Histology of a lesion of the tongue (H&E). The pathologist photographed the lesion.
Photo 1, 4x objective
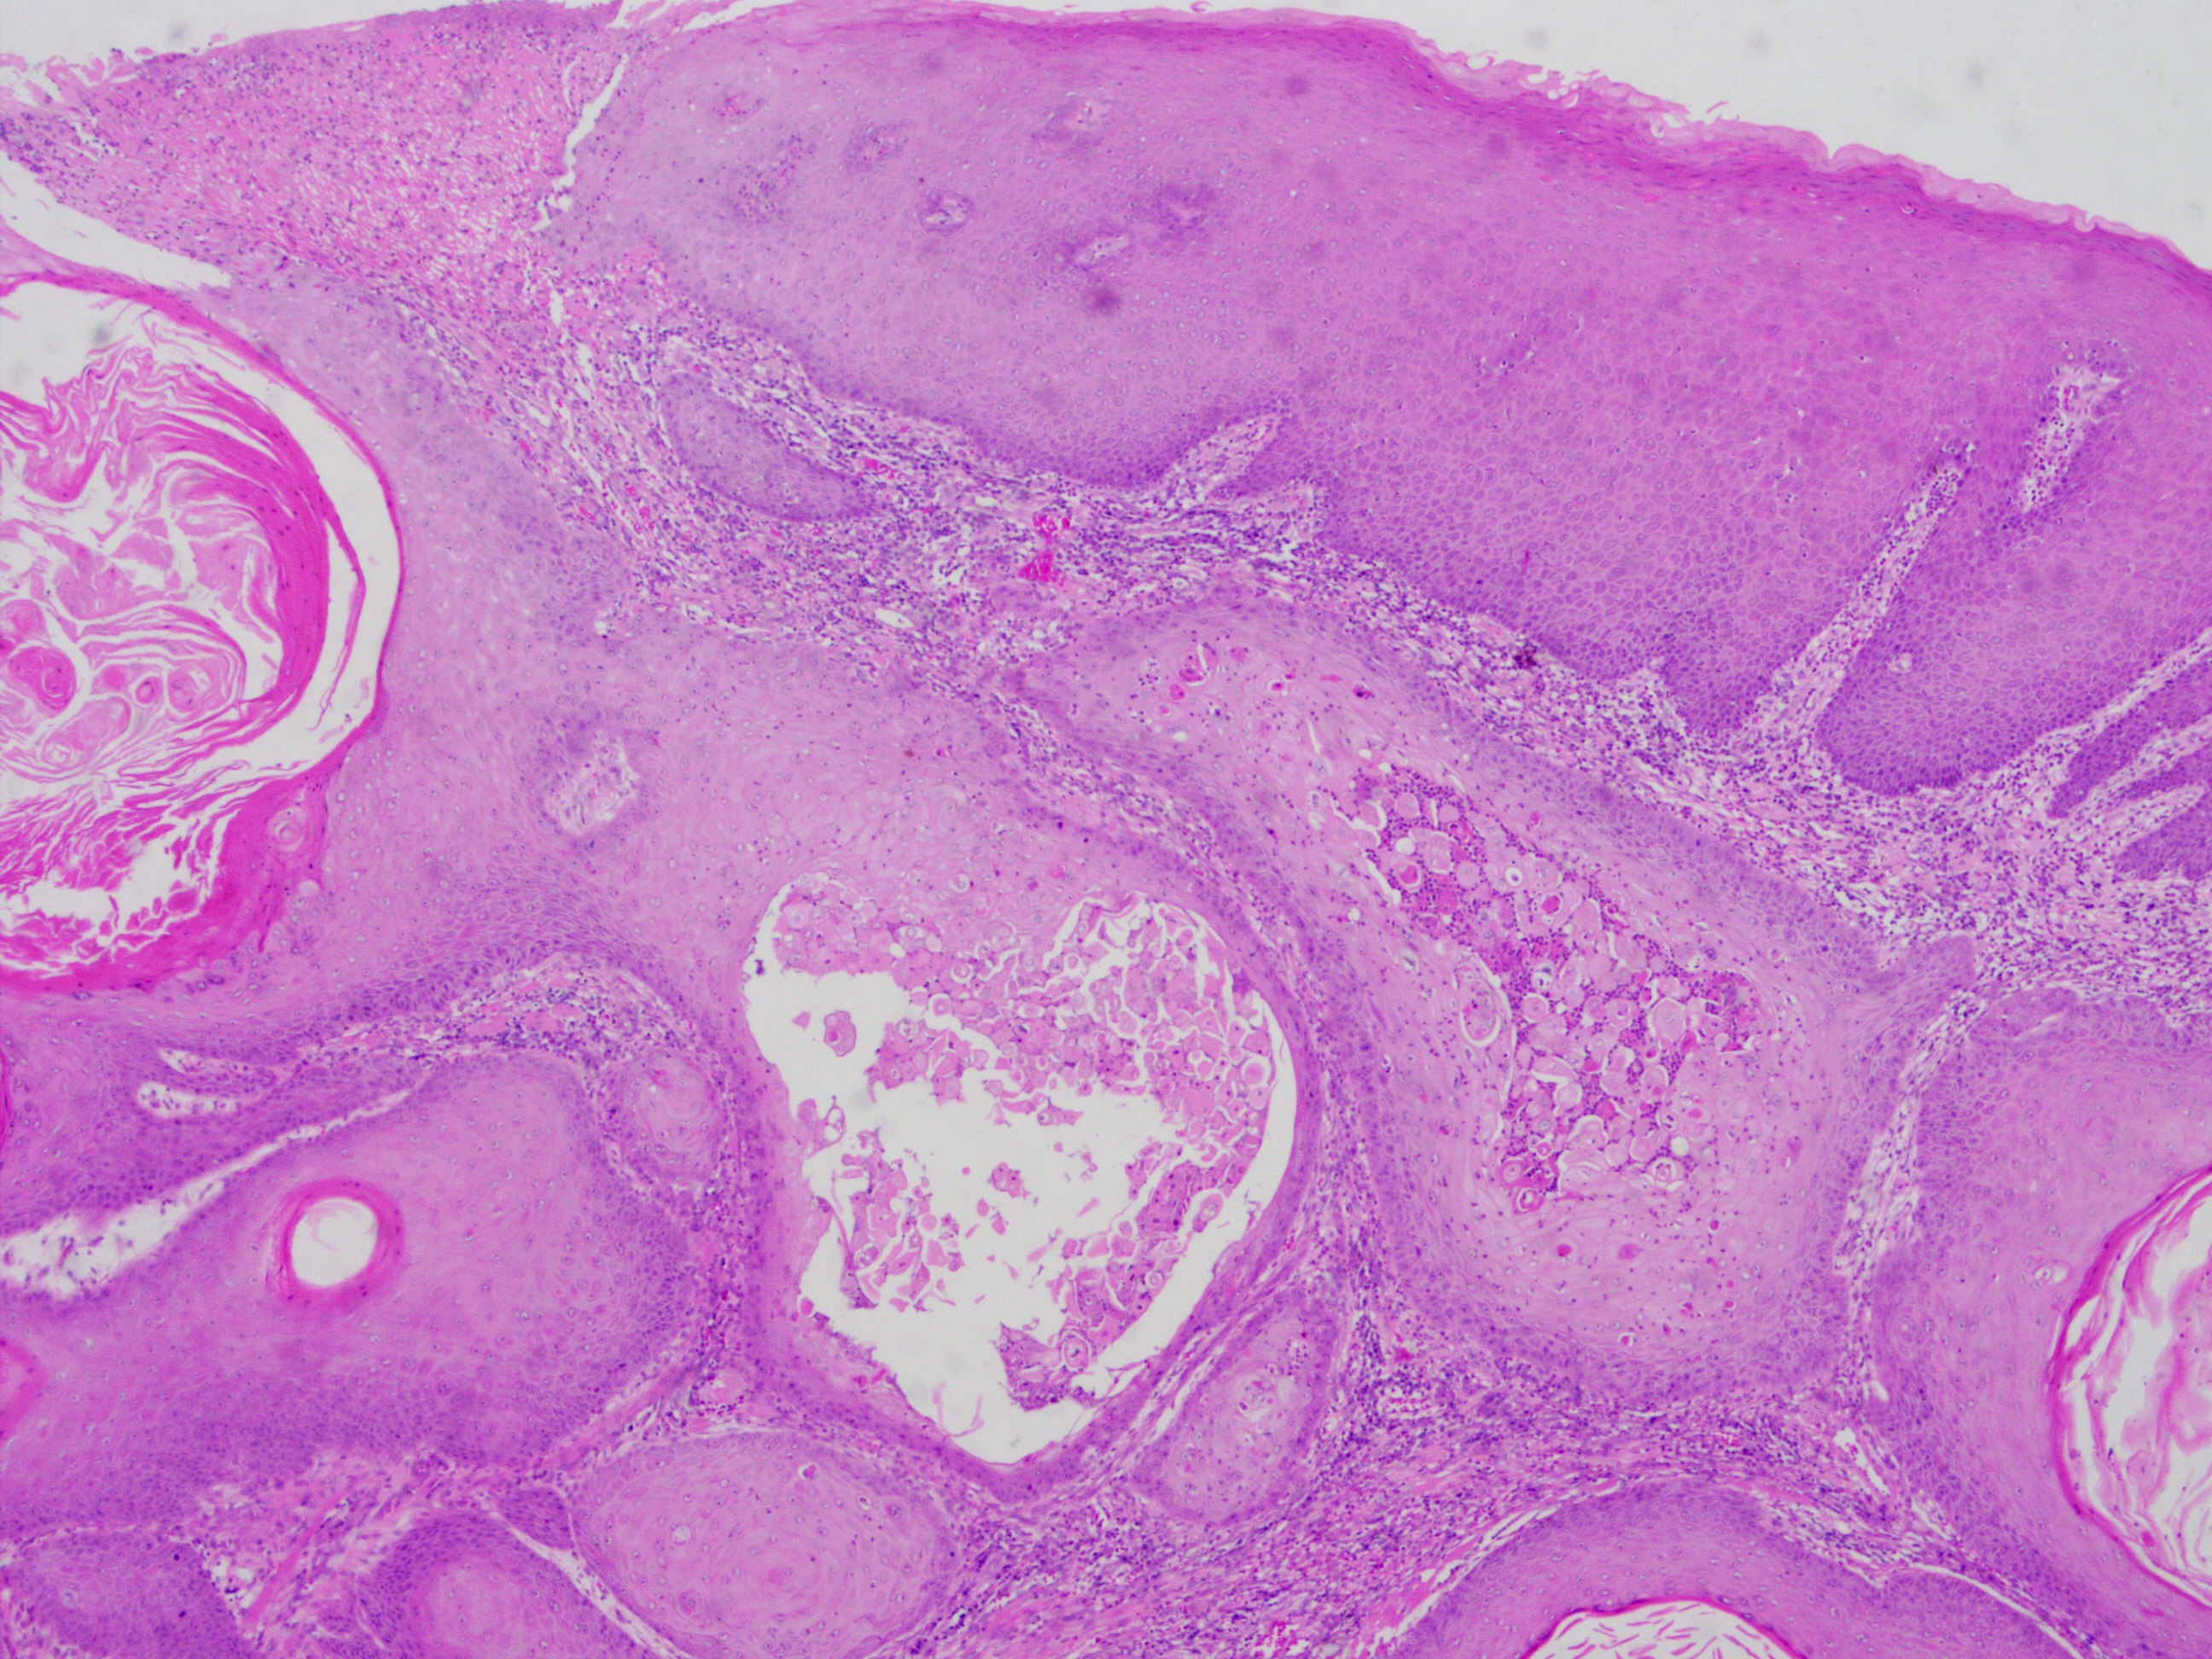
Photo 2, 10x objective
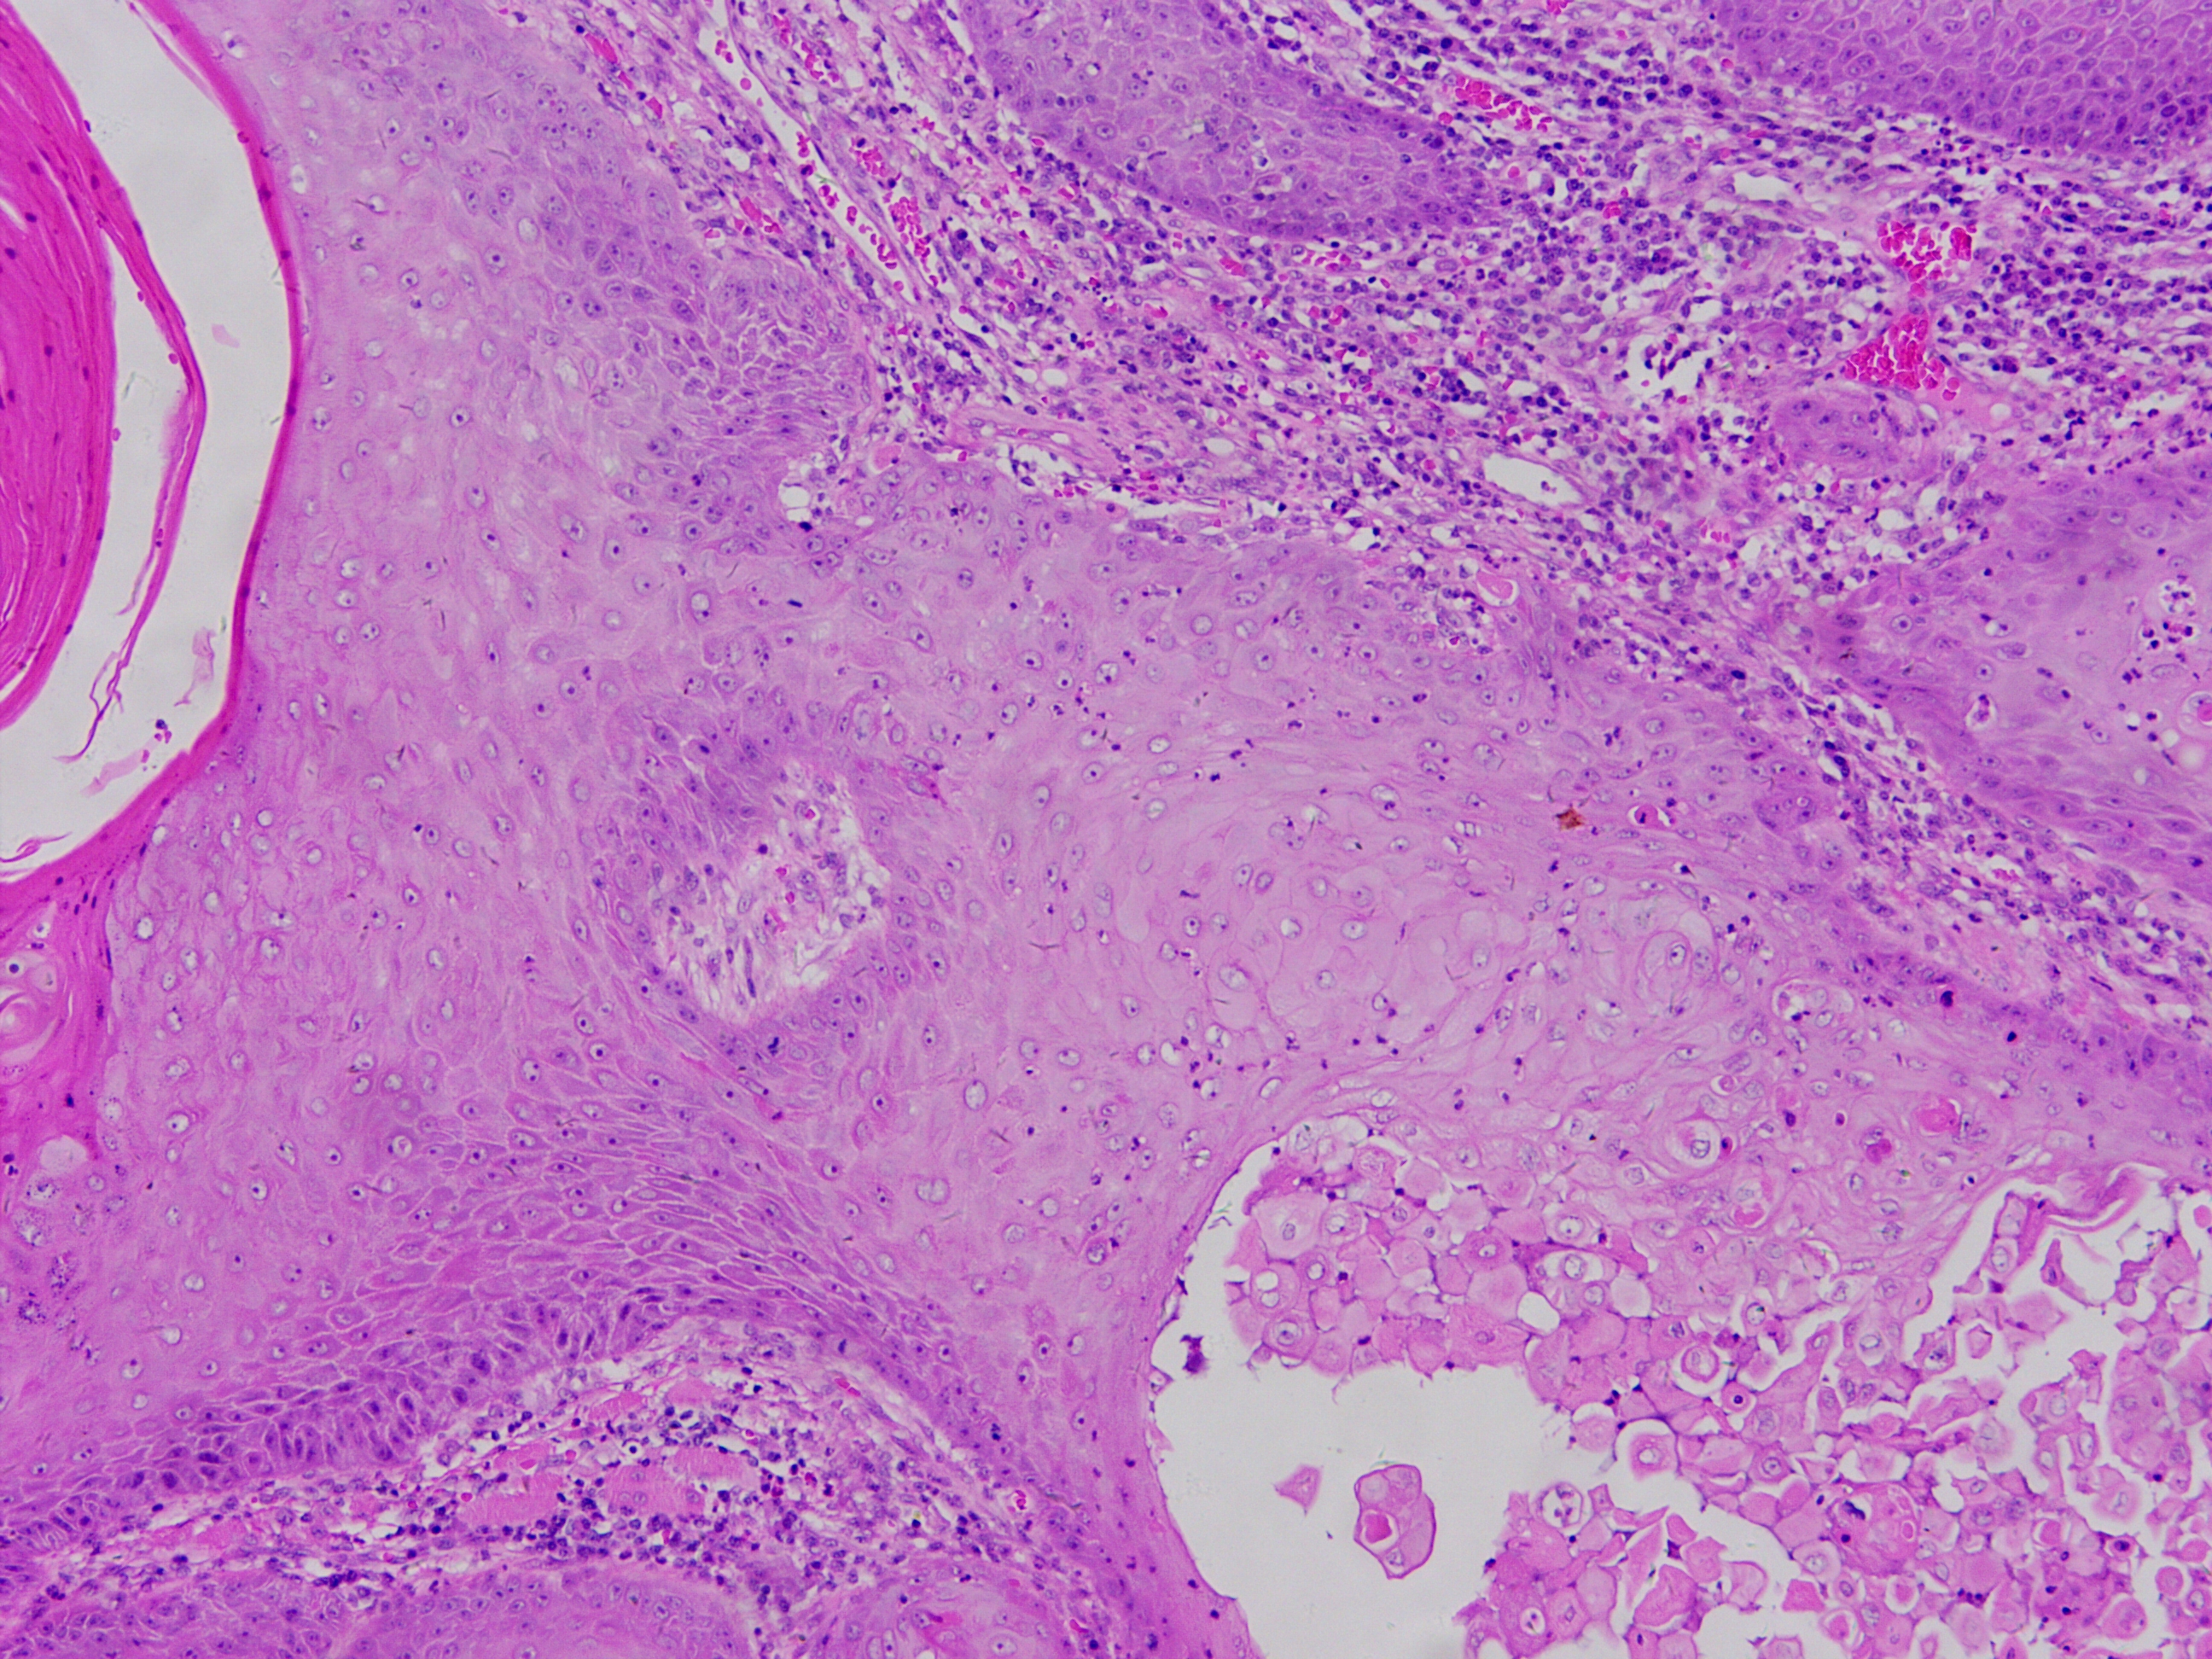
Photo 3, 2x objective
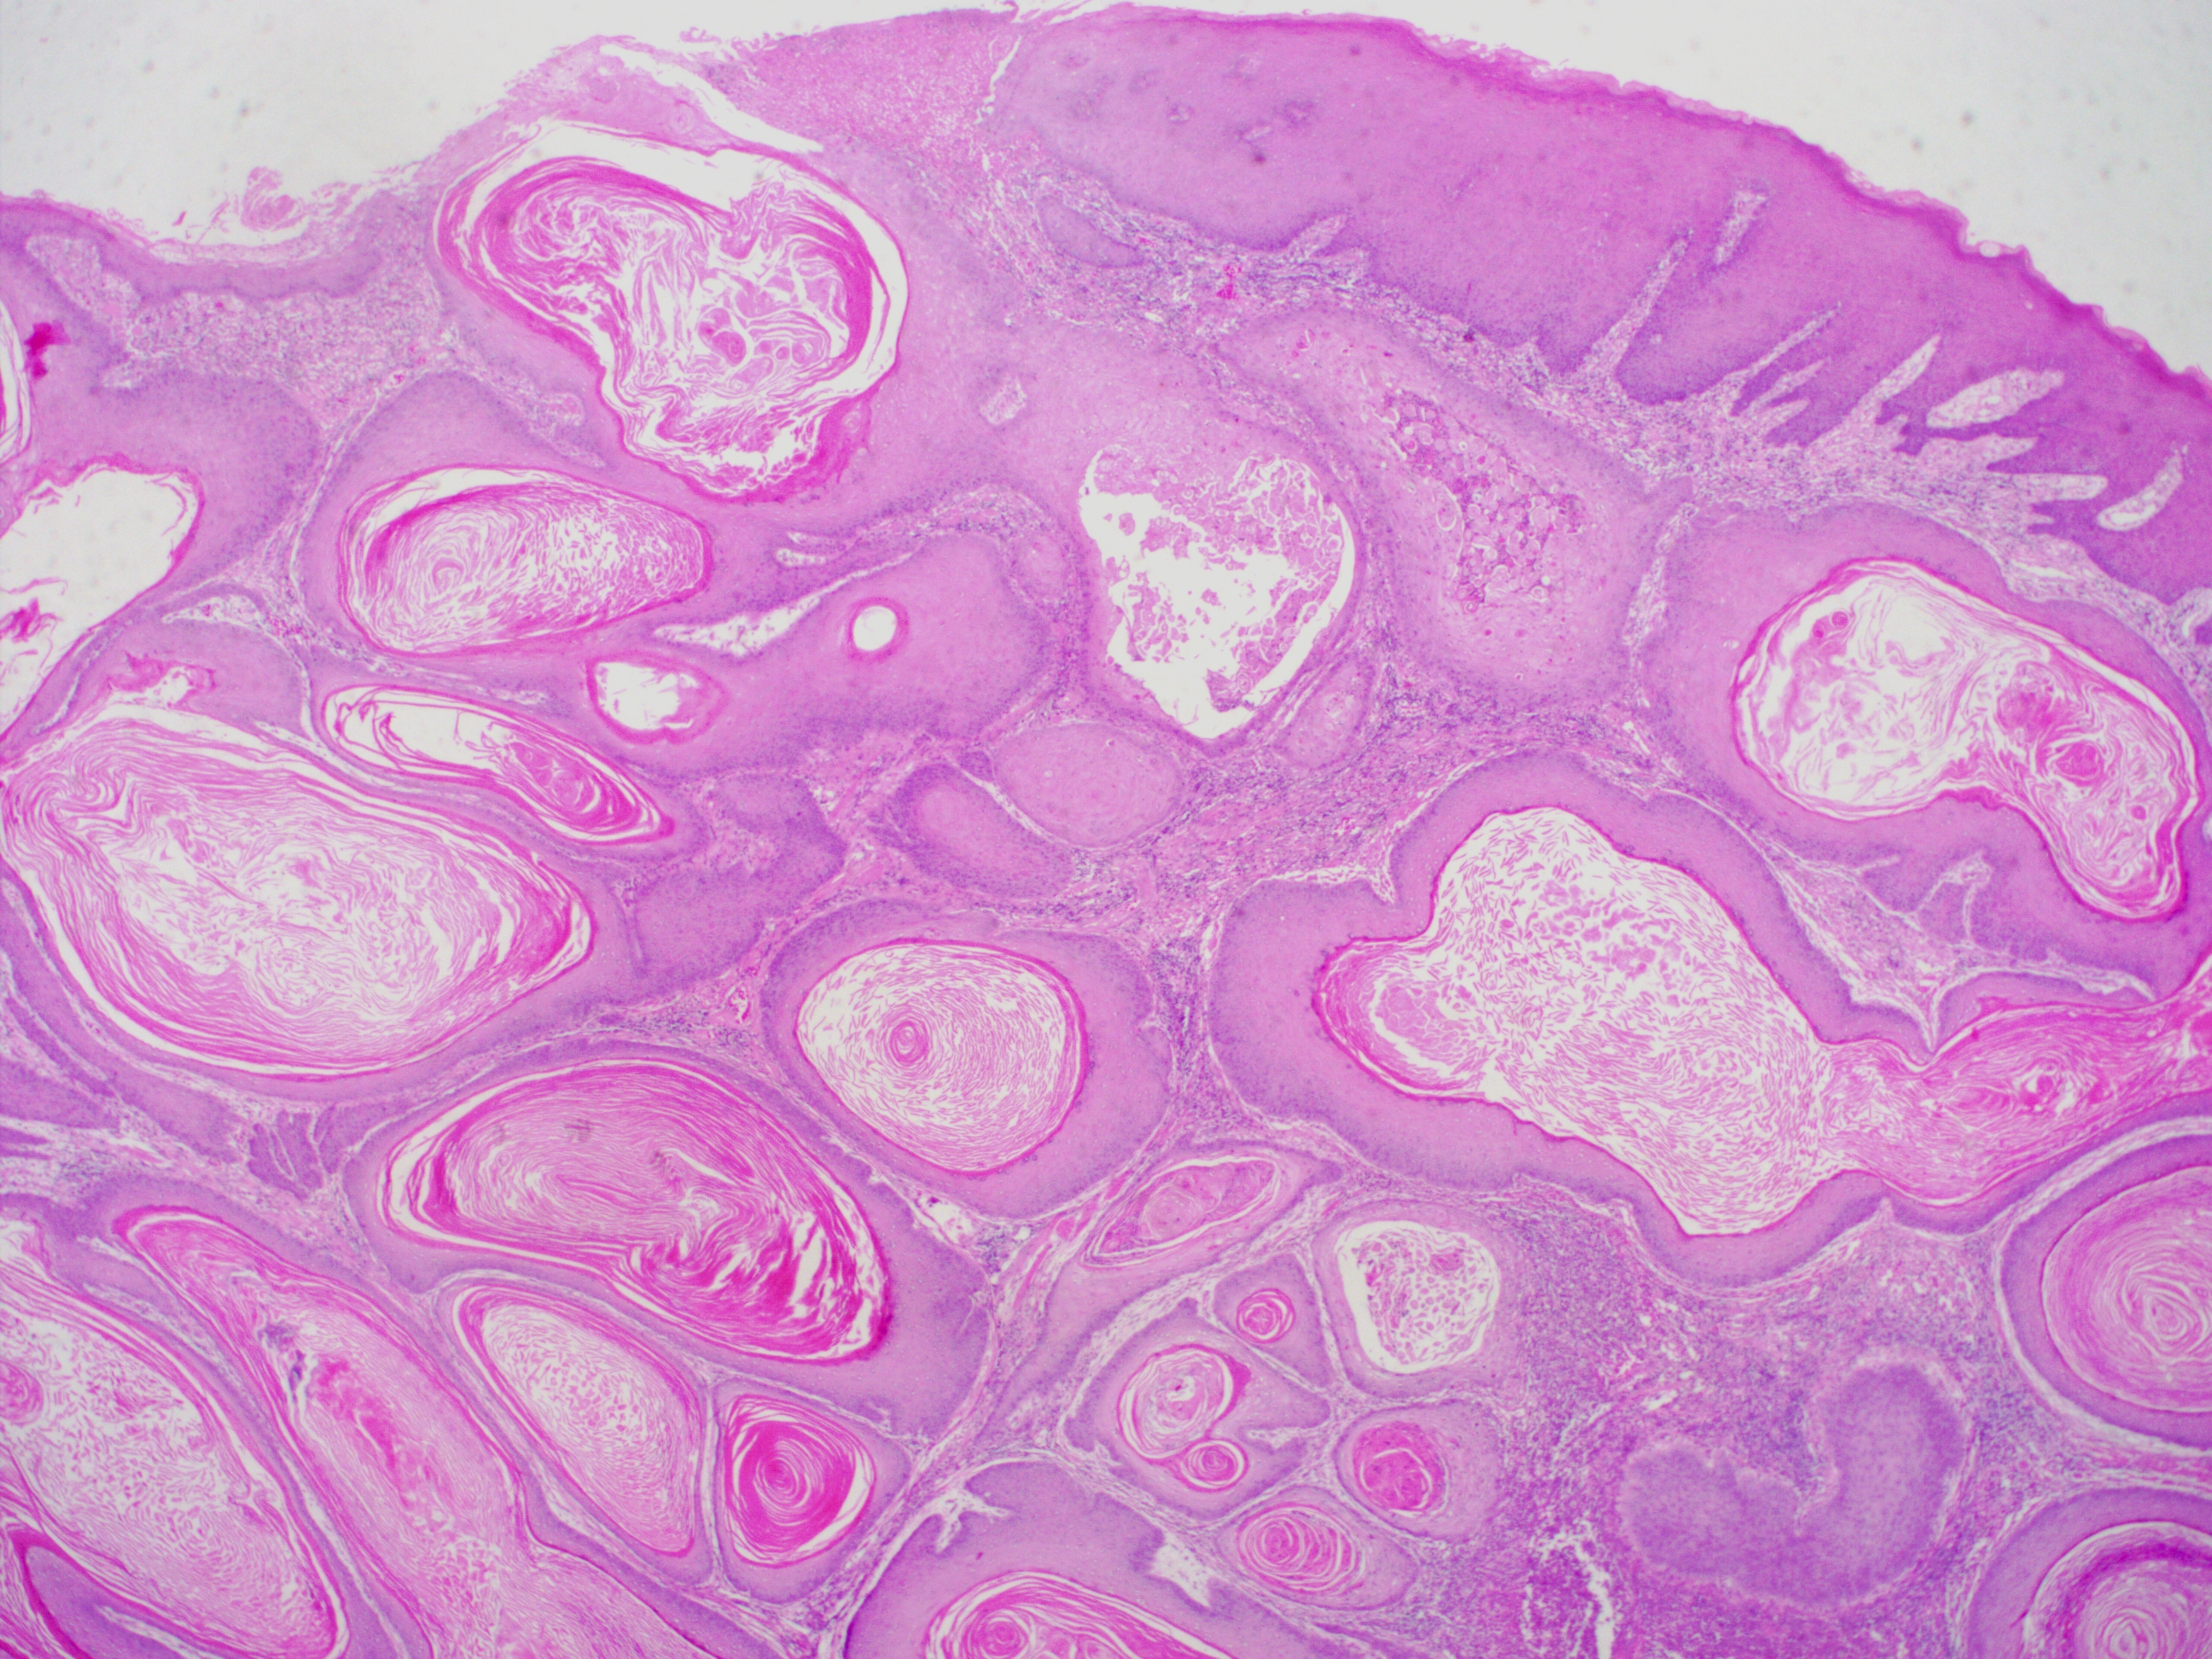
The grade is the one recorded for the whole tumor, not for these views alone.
{"diagnosis": "oral squamous cell carcinoma", "differentiation": "well differentiated"}